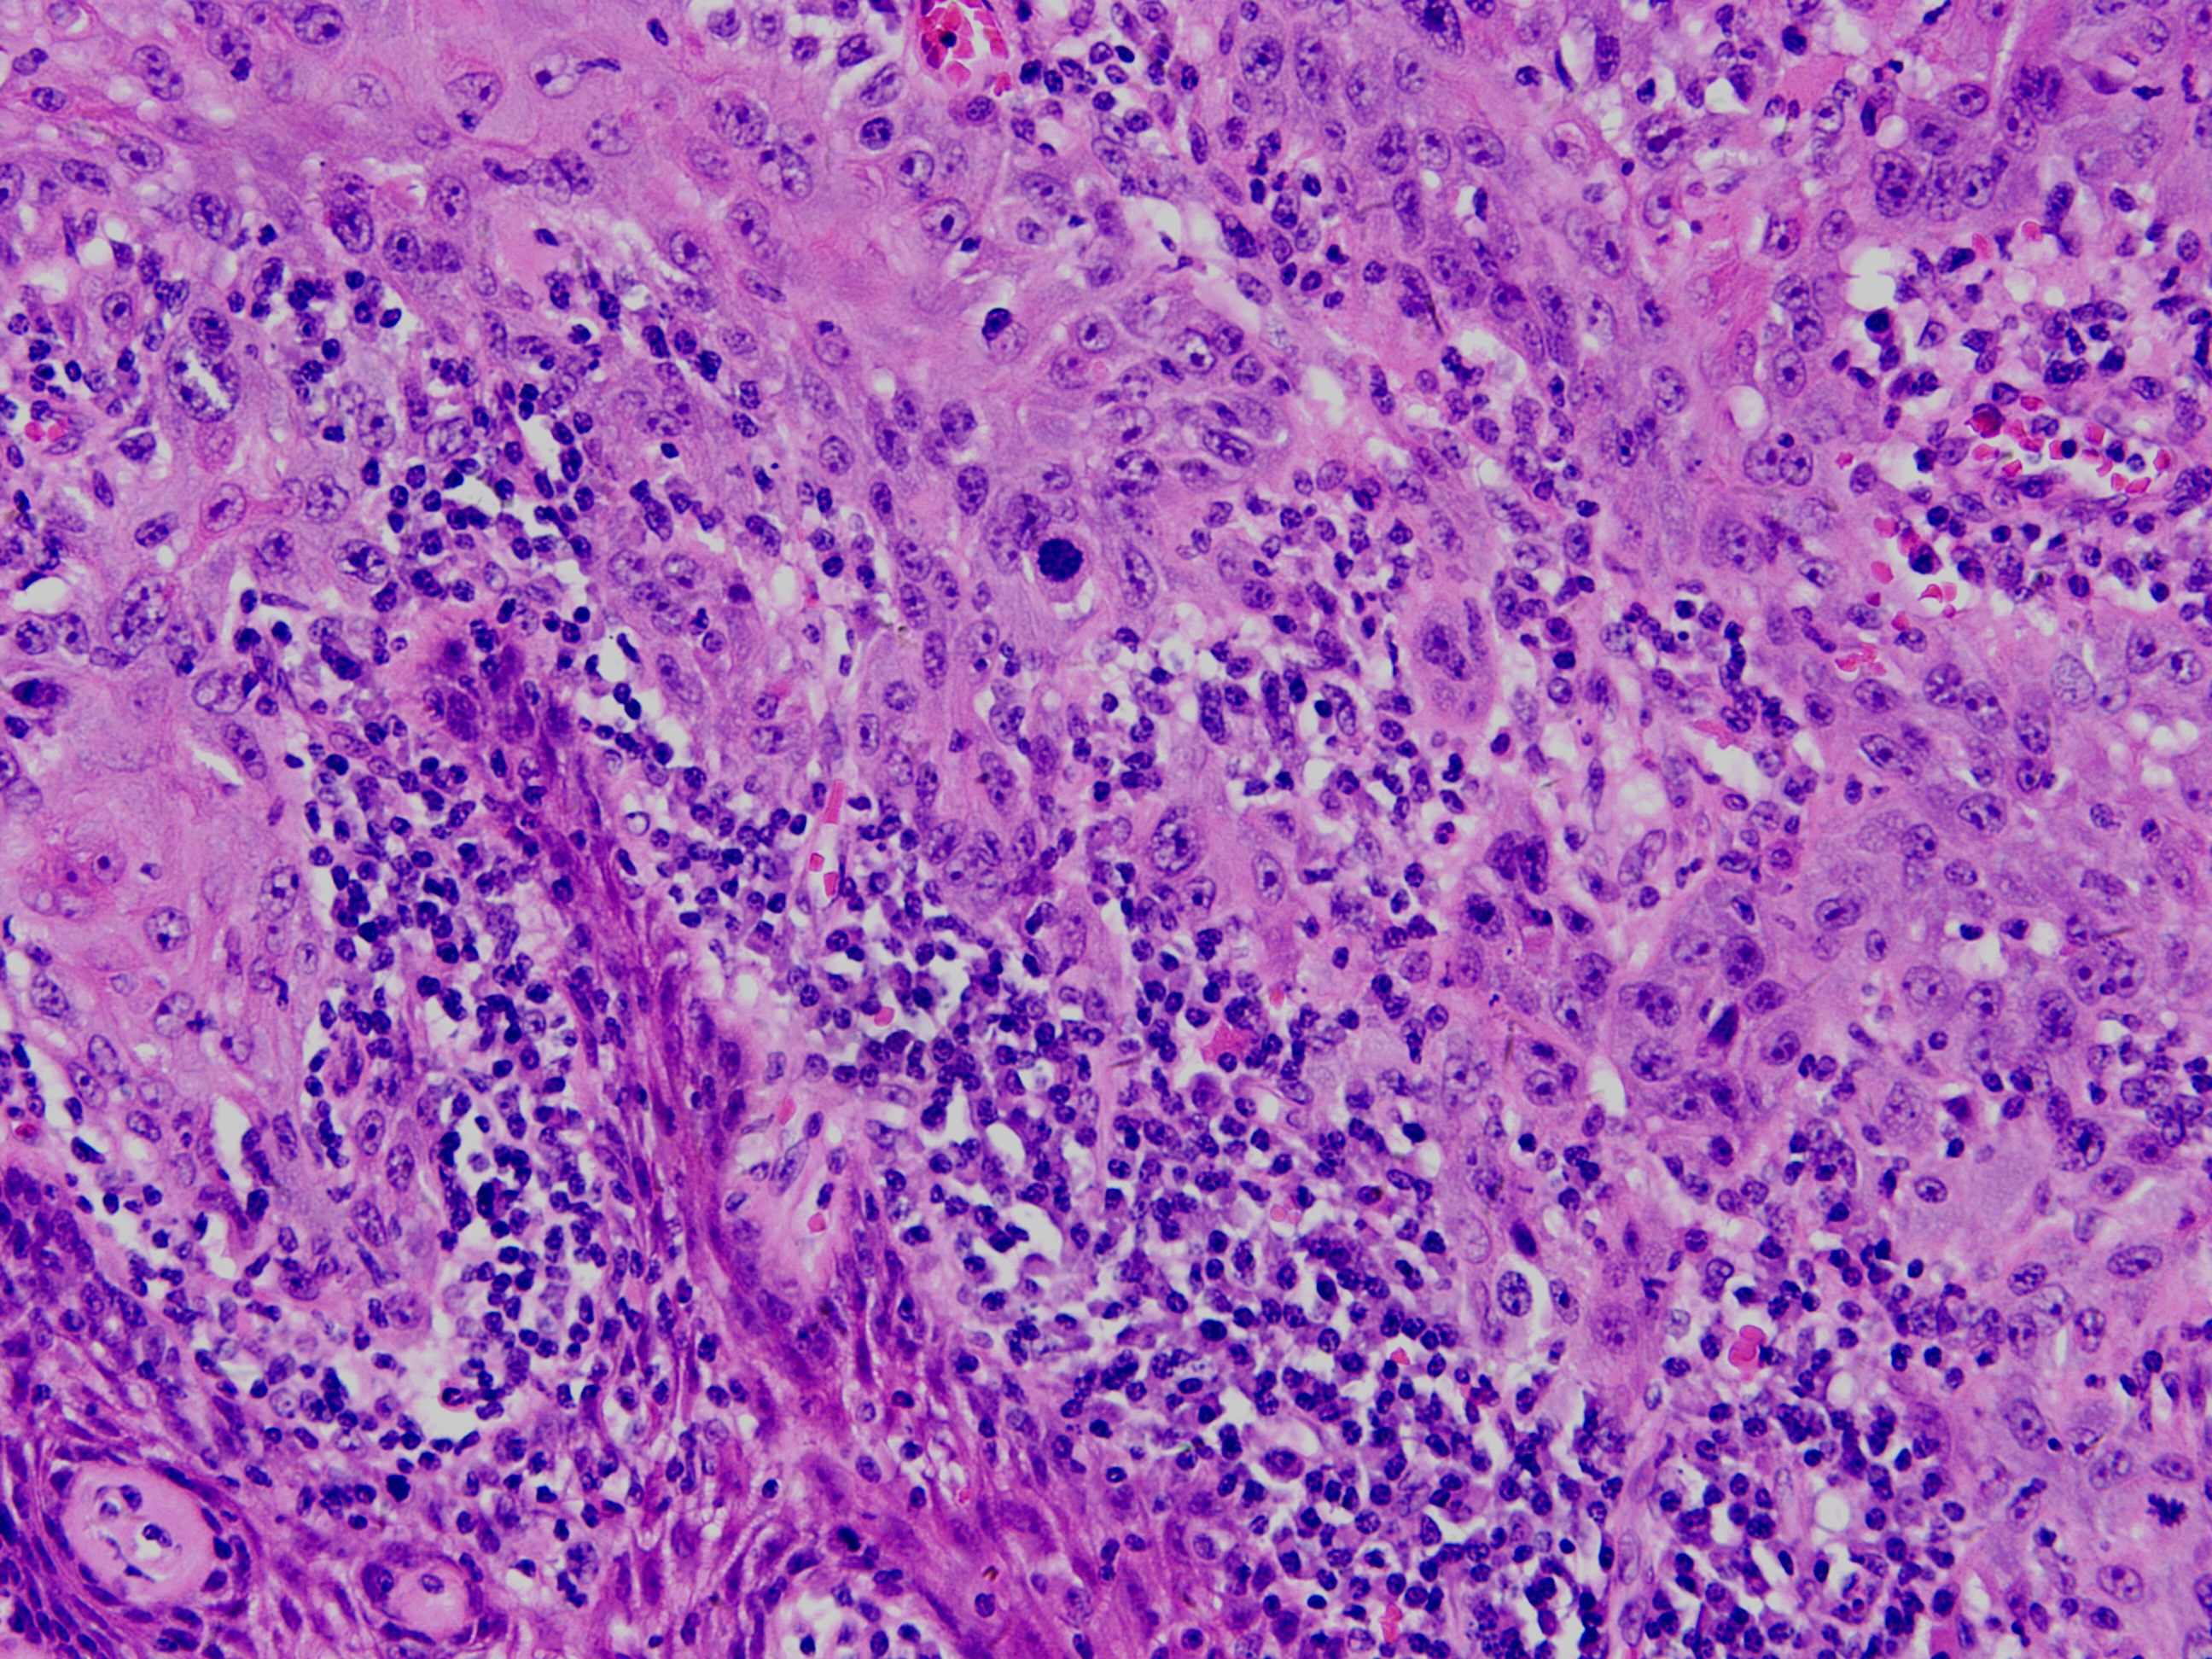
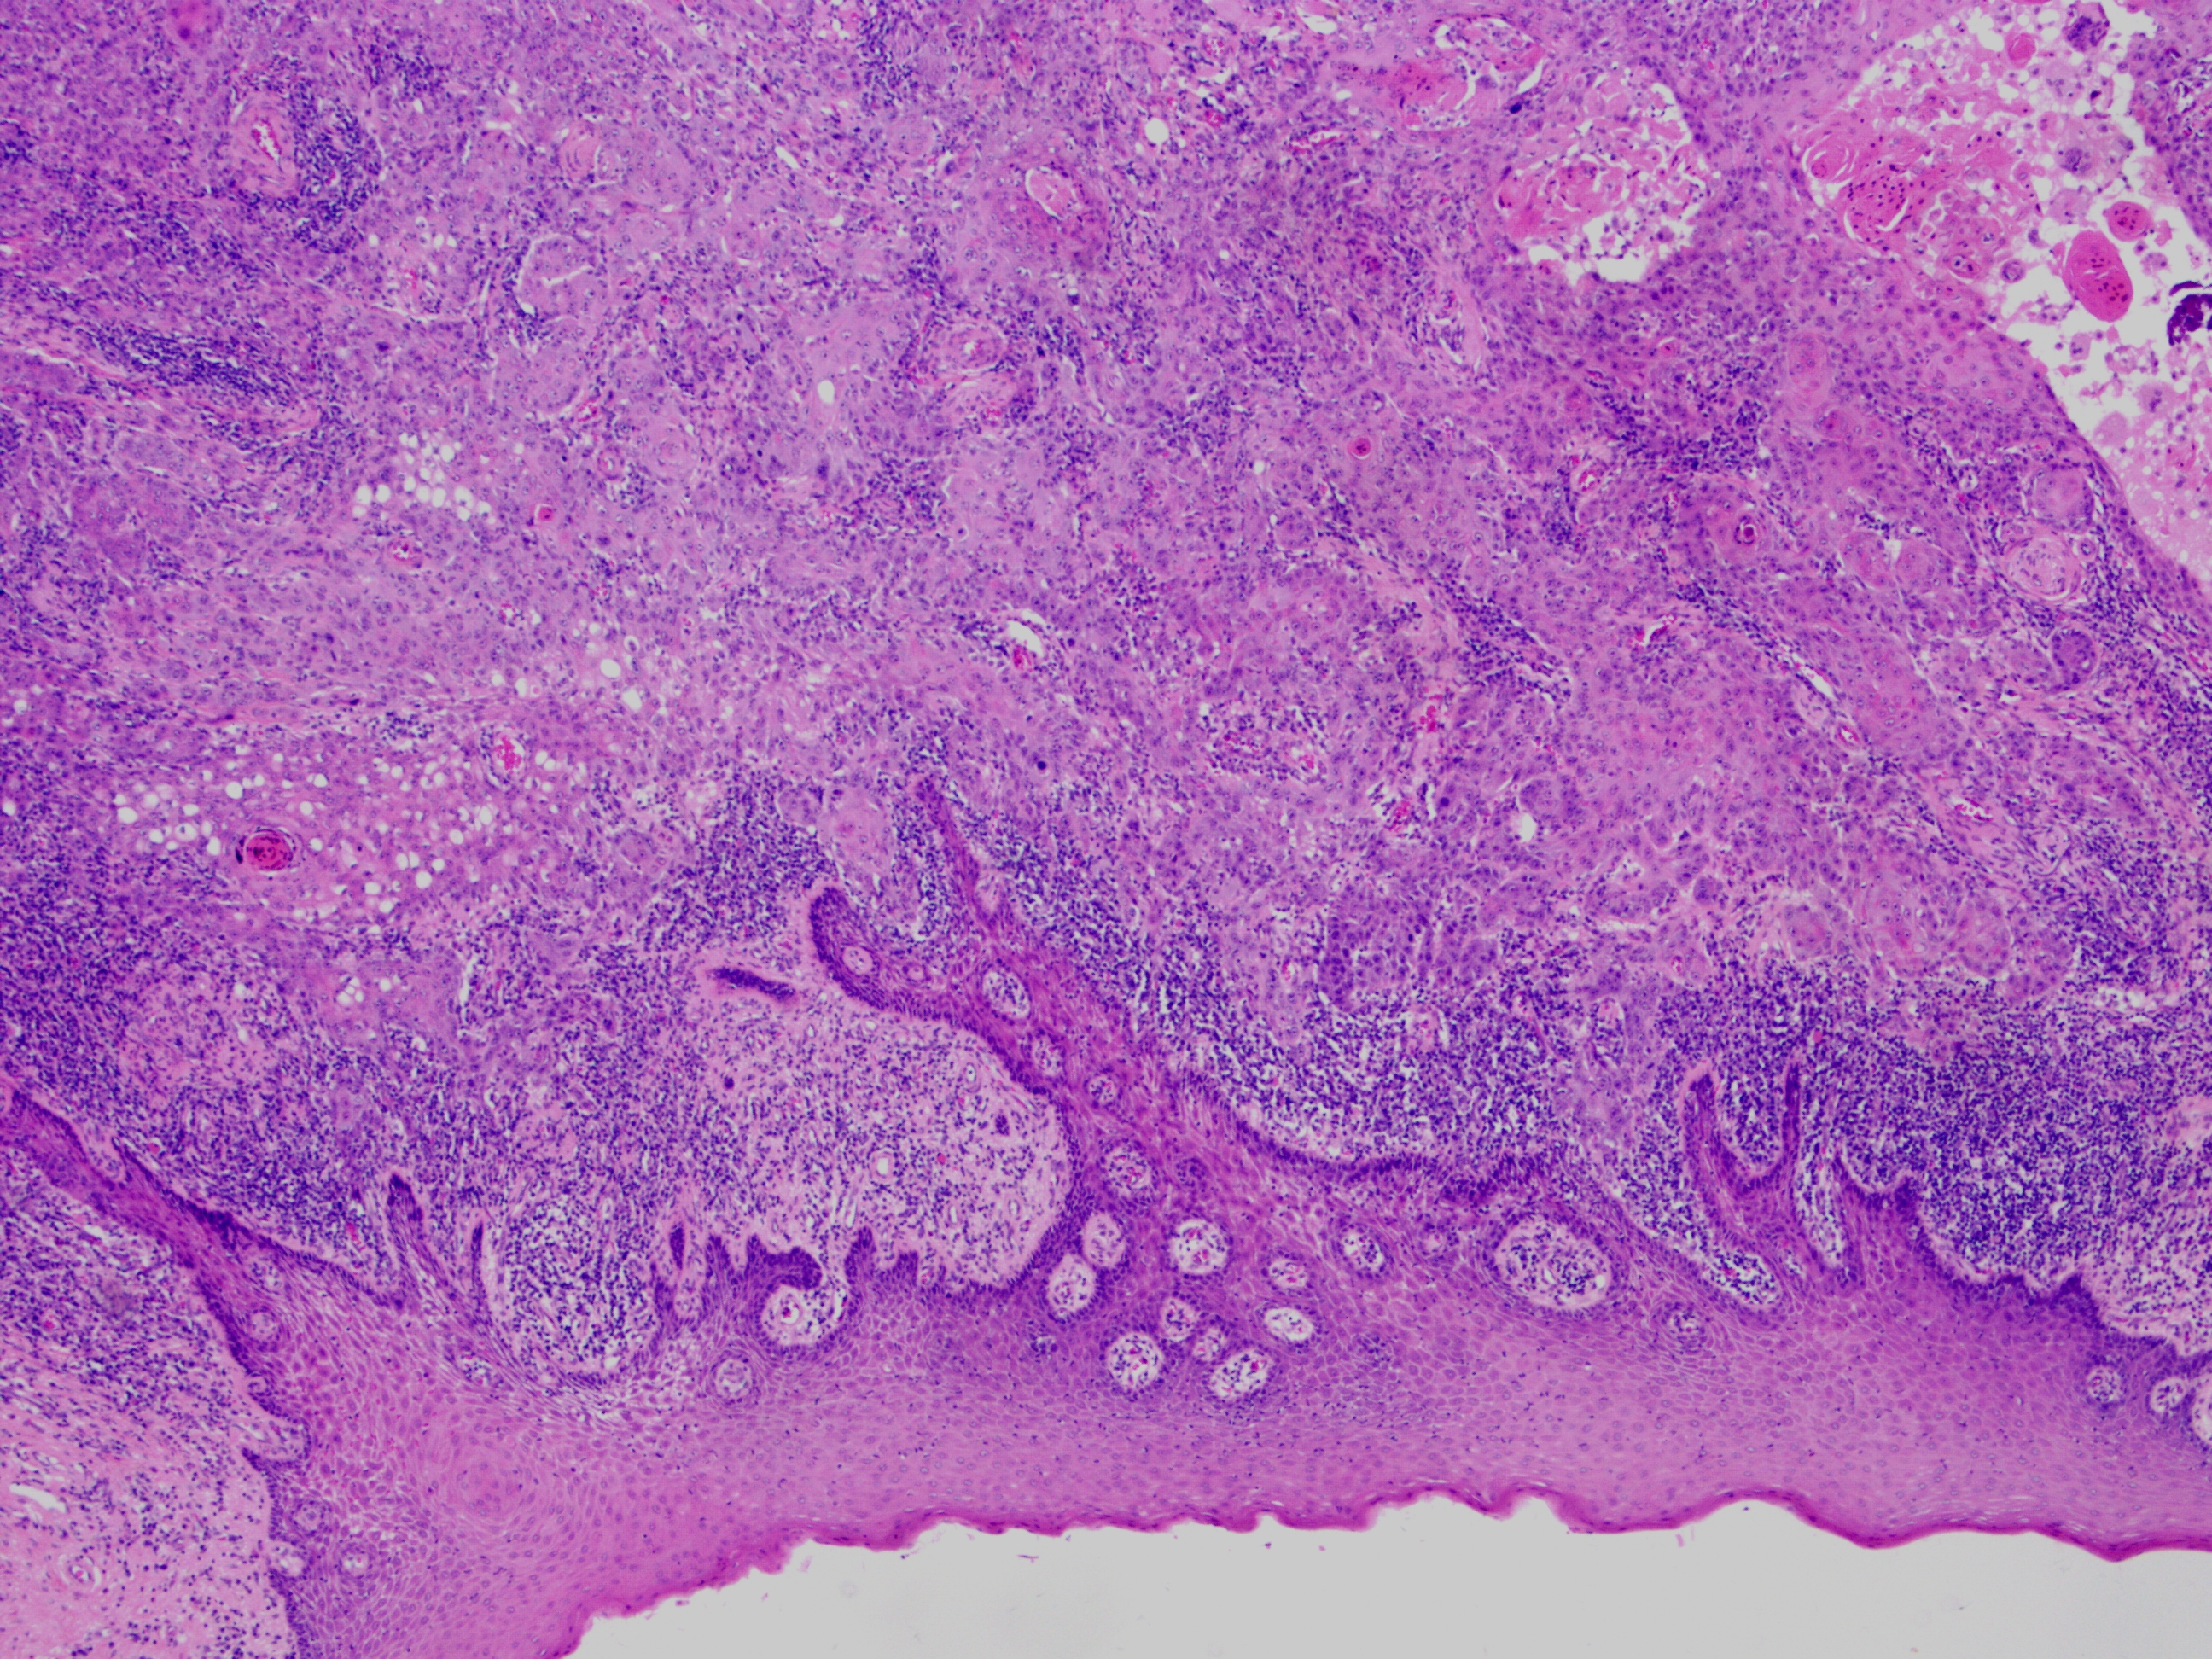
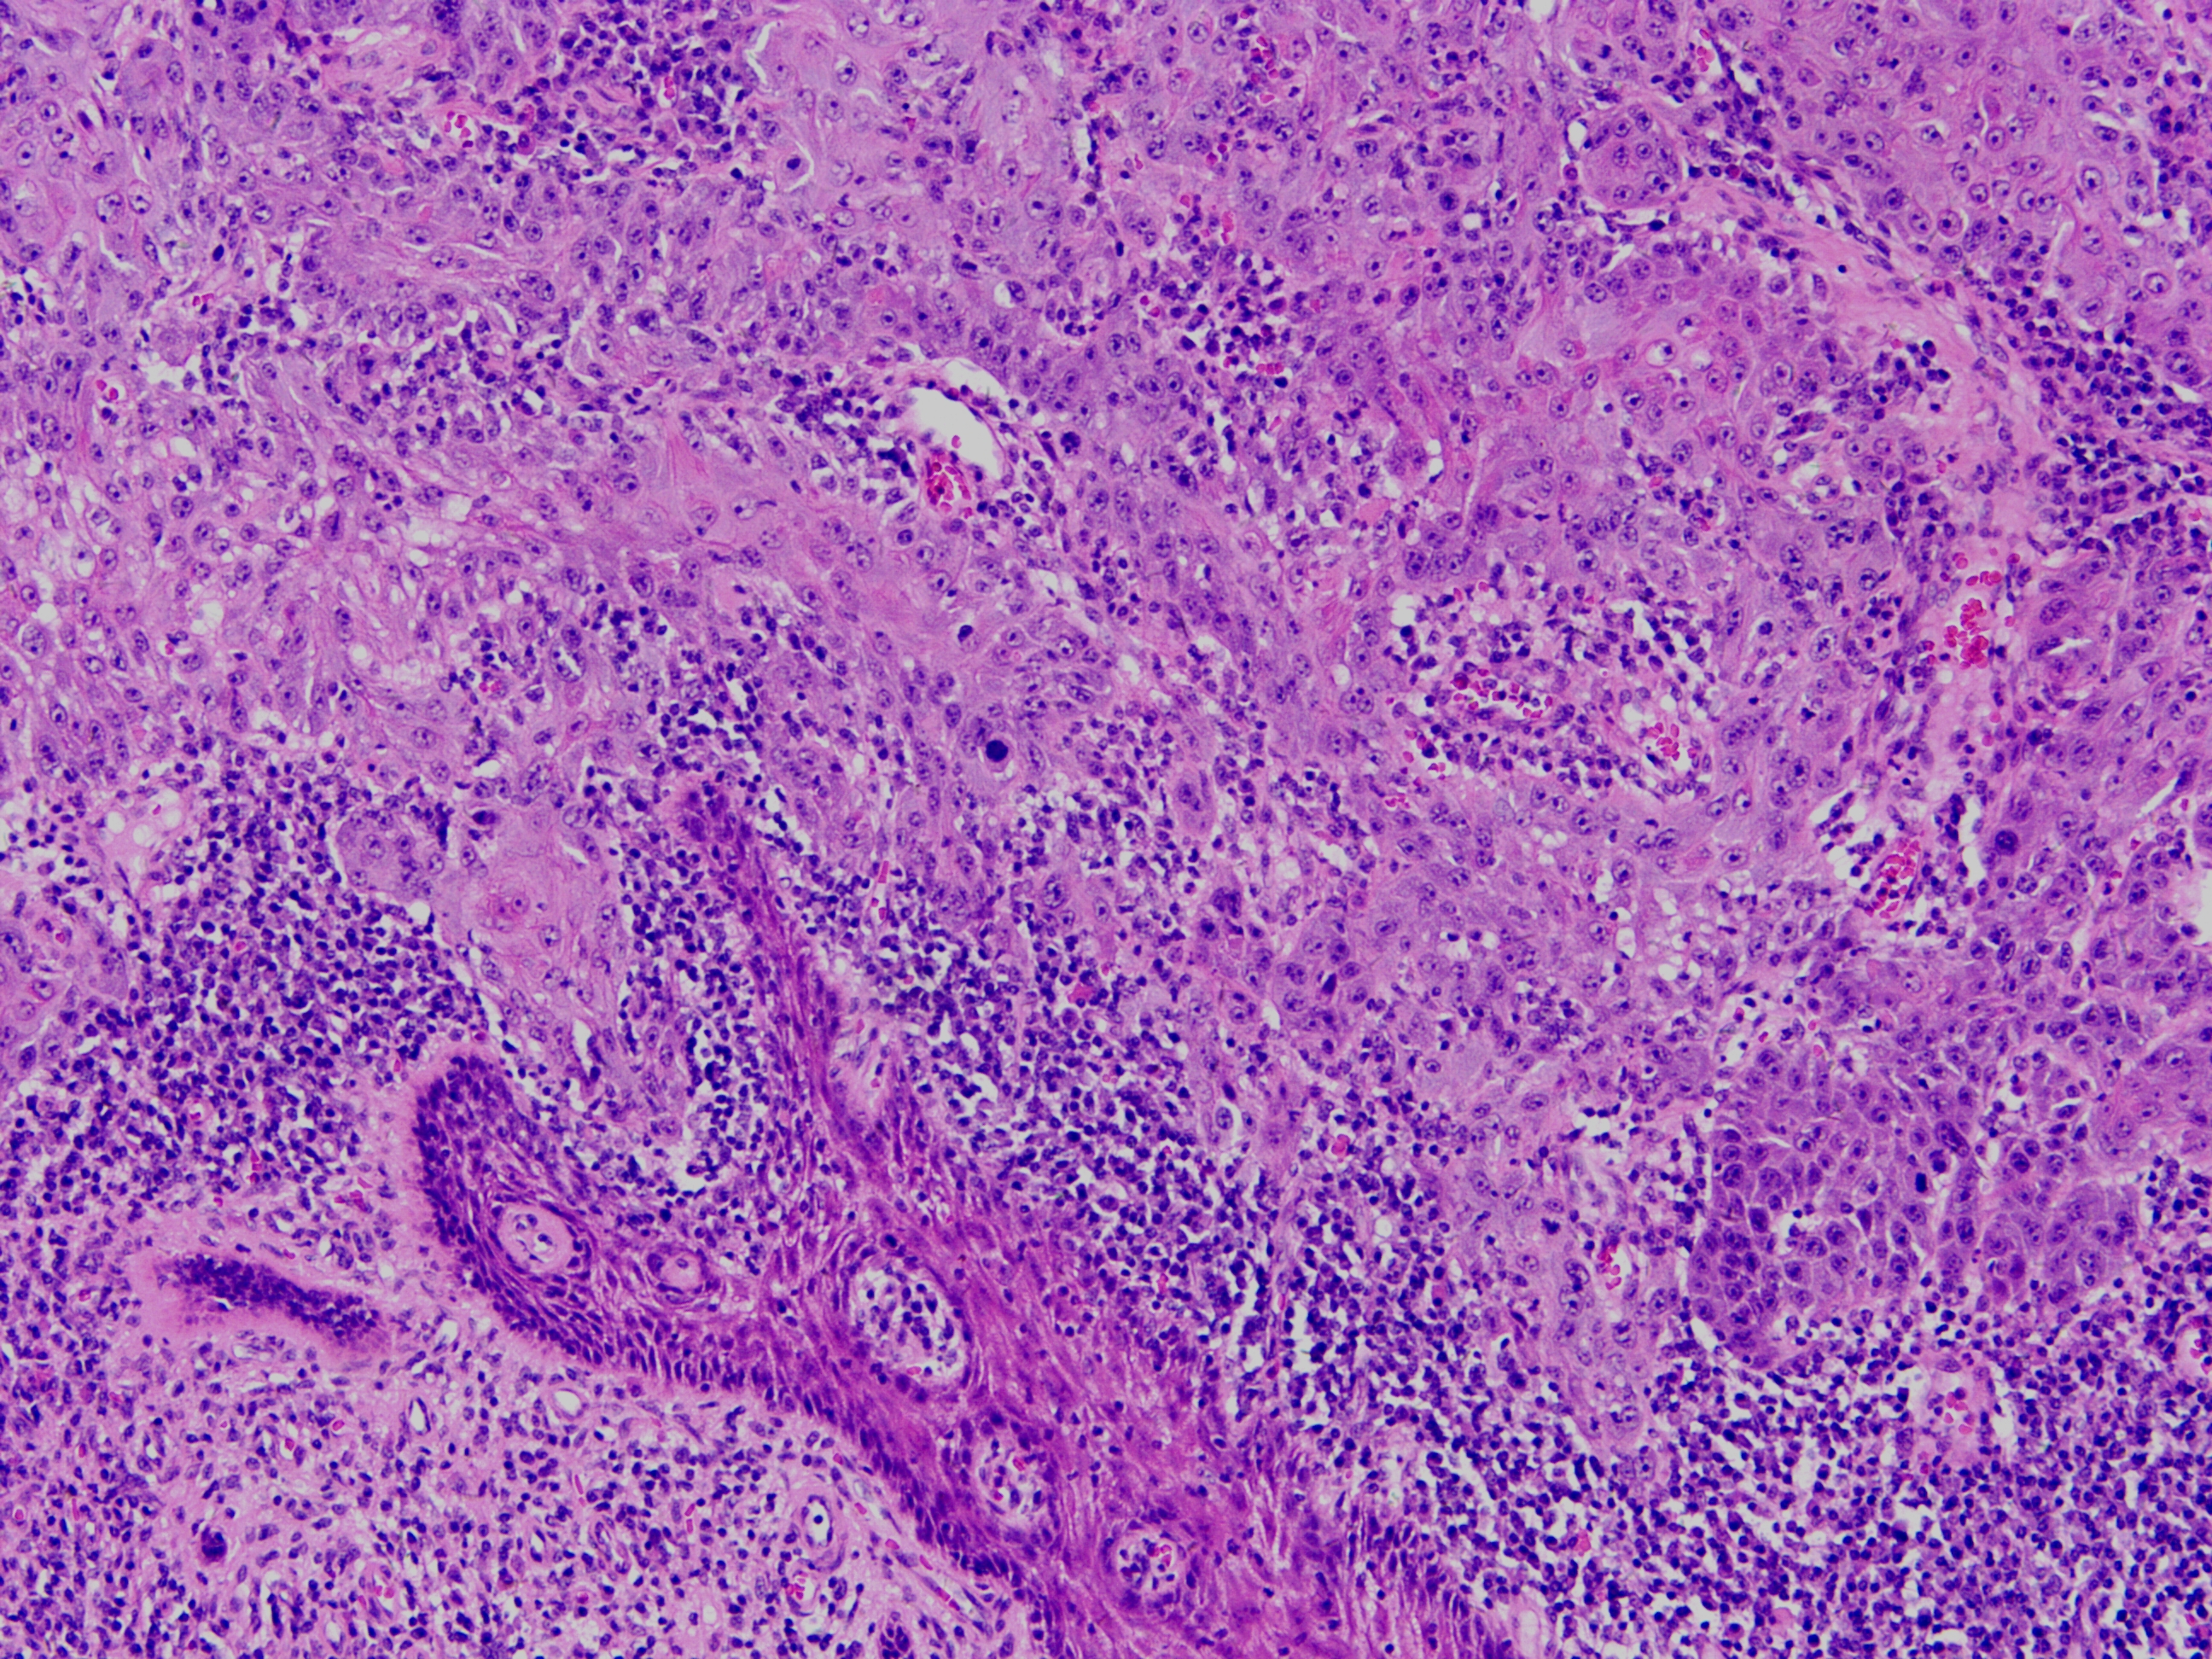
Three microscope photos using 20x, 4x and 10x objectives, in that order: a lesion removed from the tongue, stained with H&E, showing the lesion.
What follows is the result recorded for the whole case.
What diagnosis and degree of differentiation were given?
Moderately differentiated oral squamous cell carcinoma.